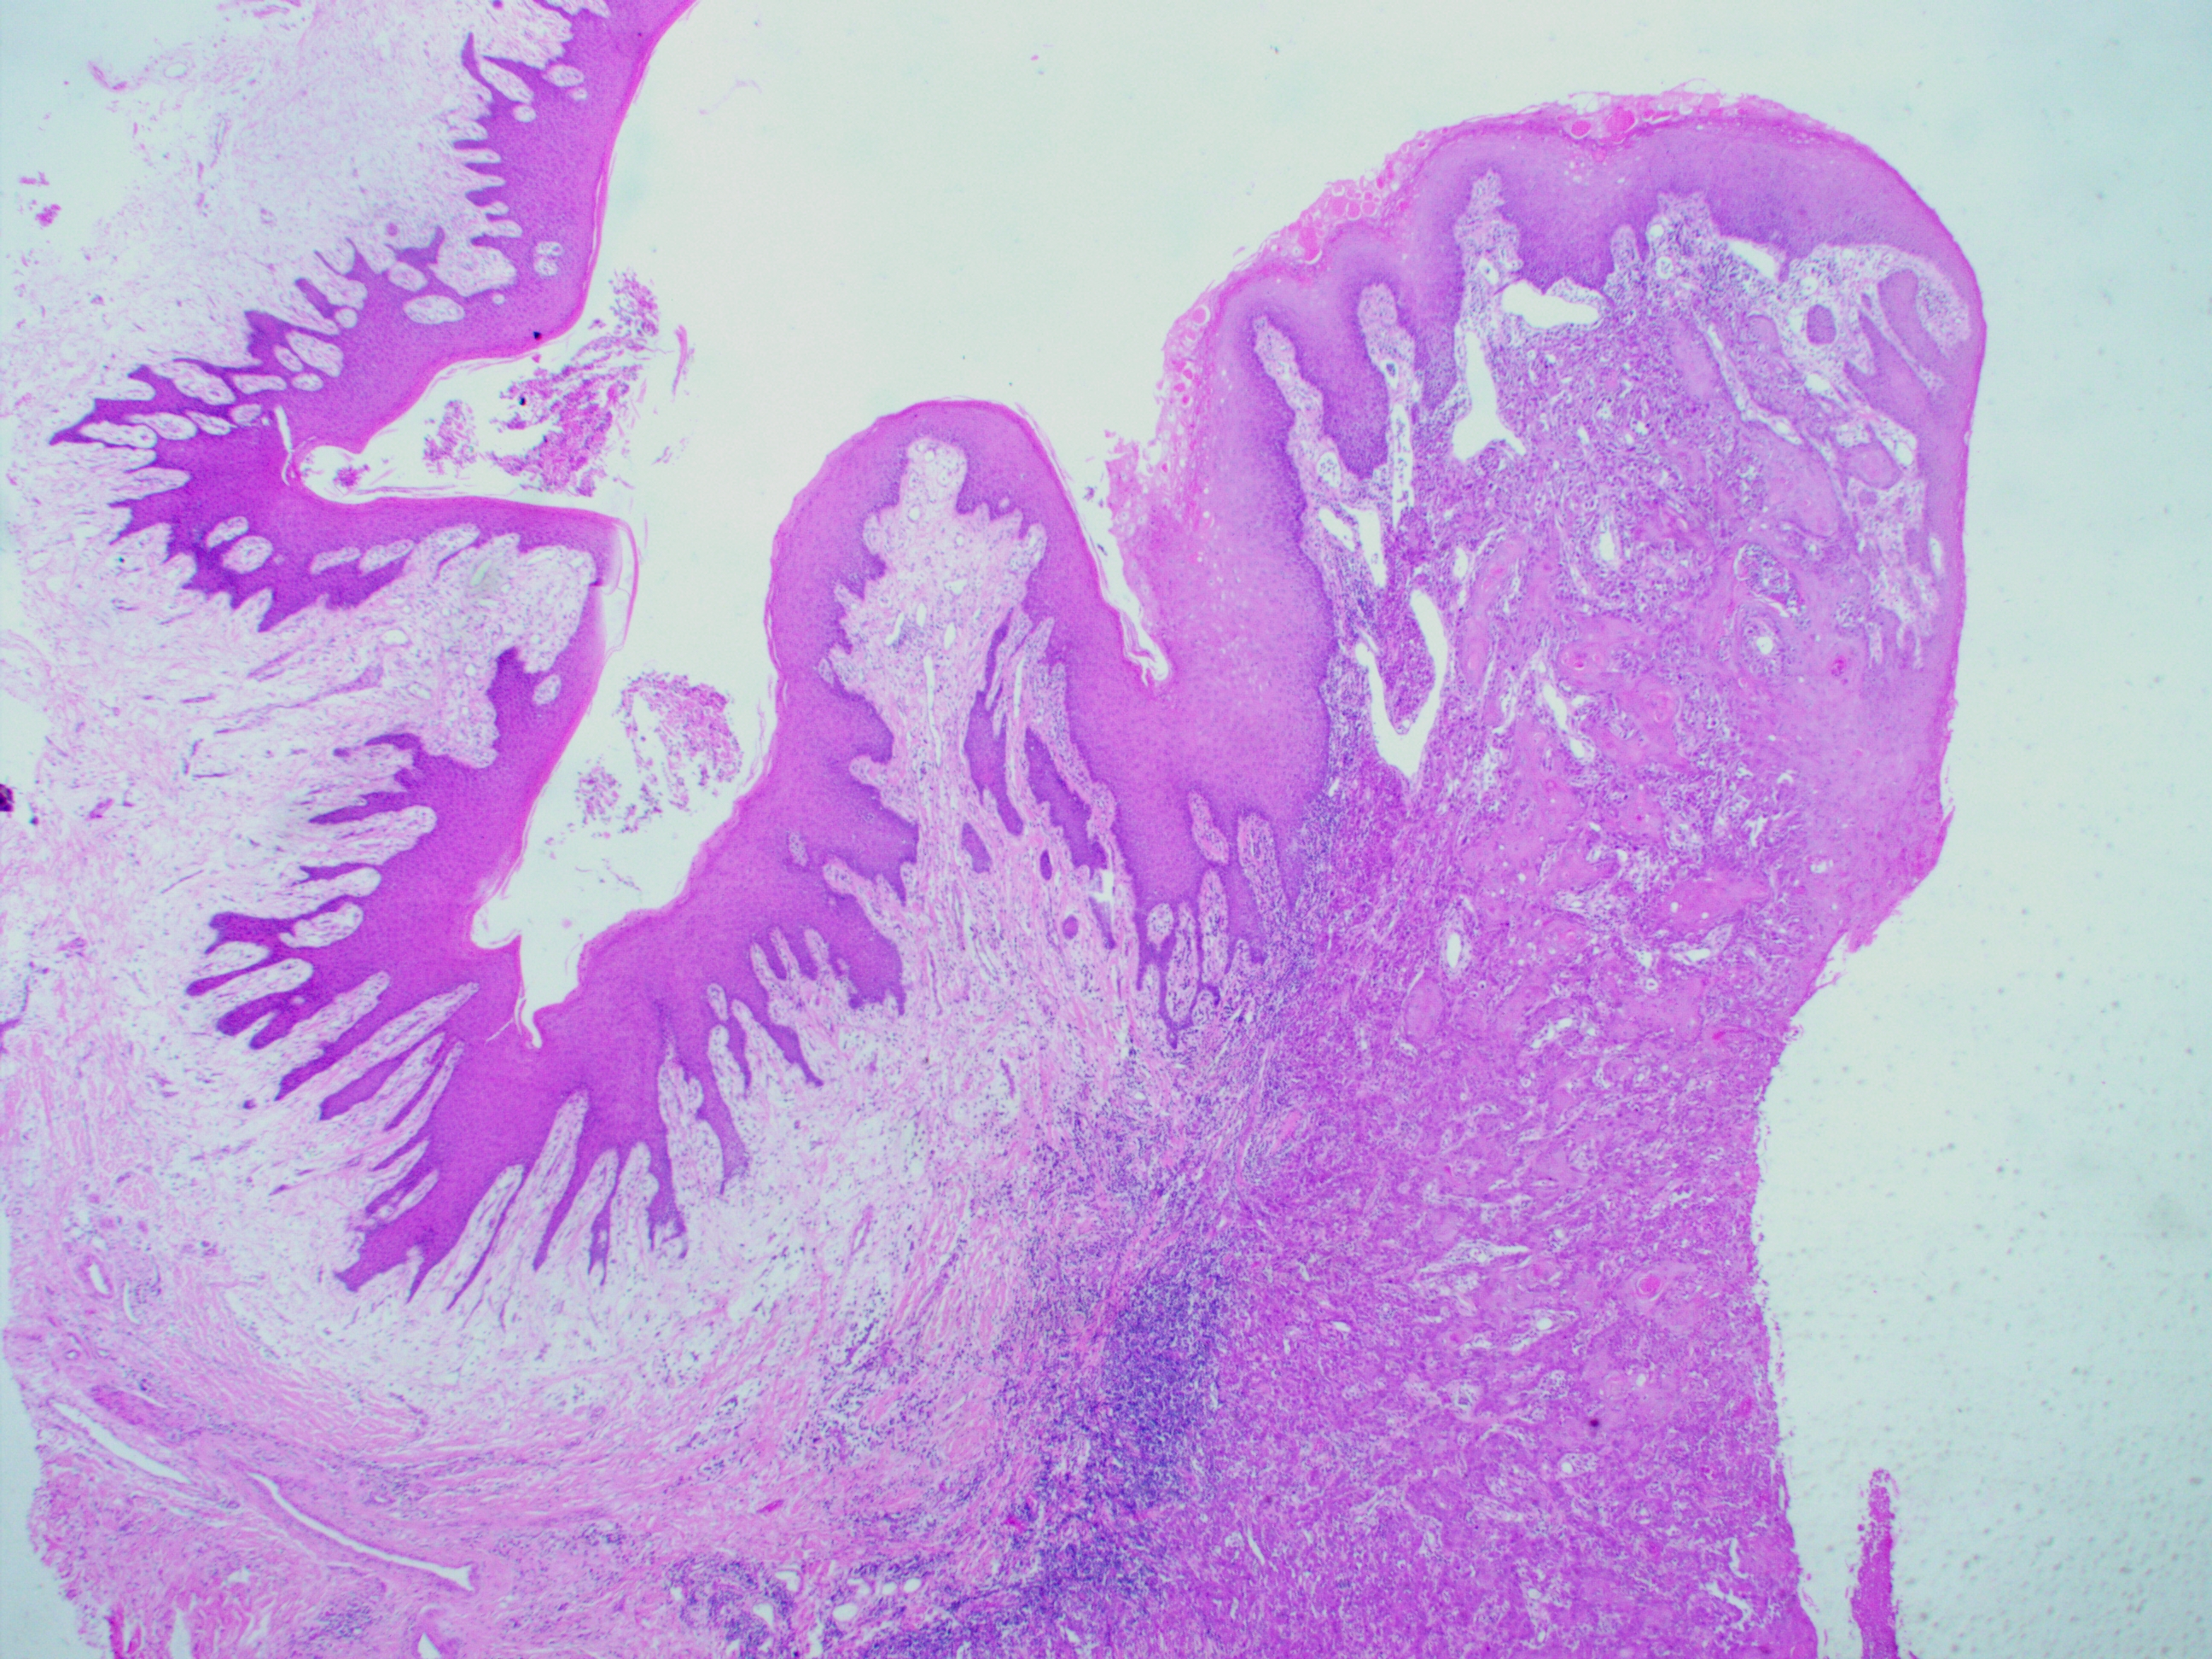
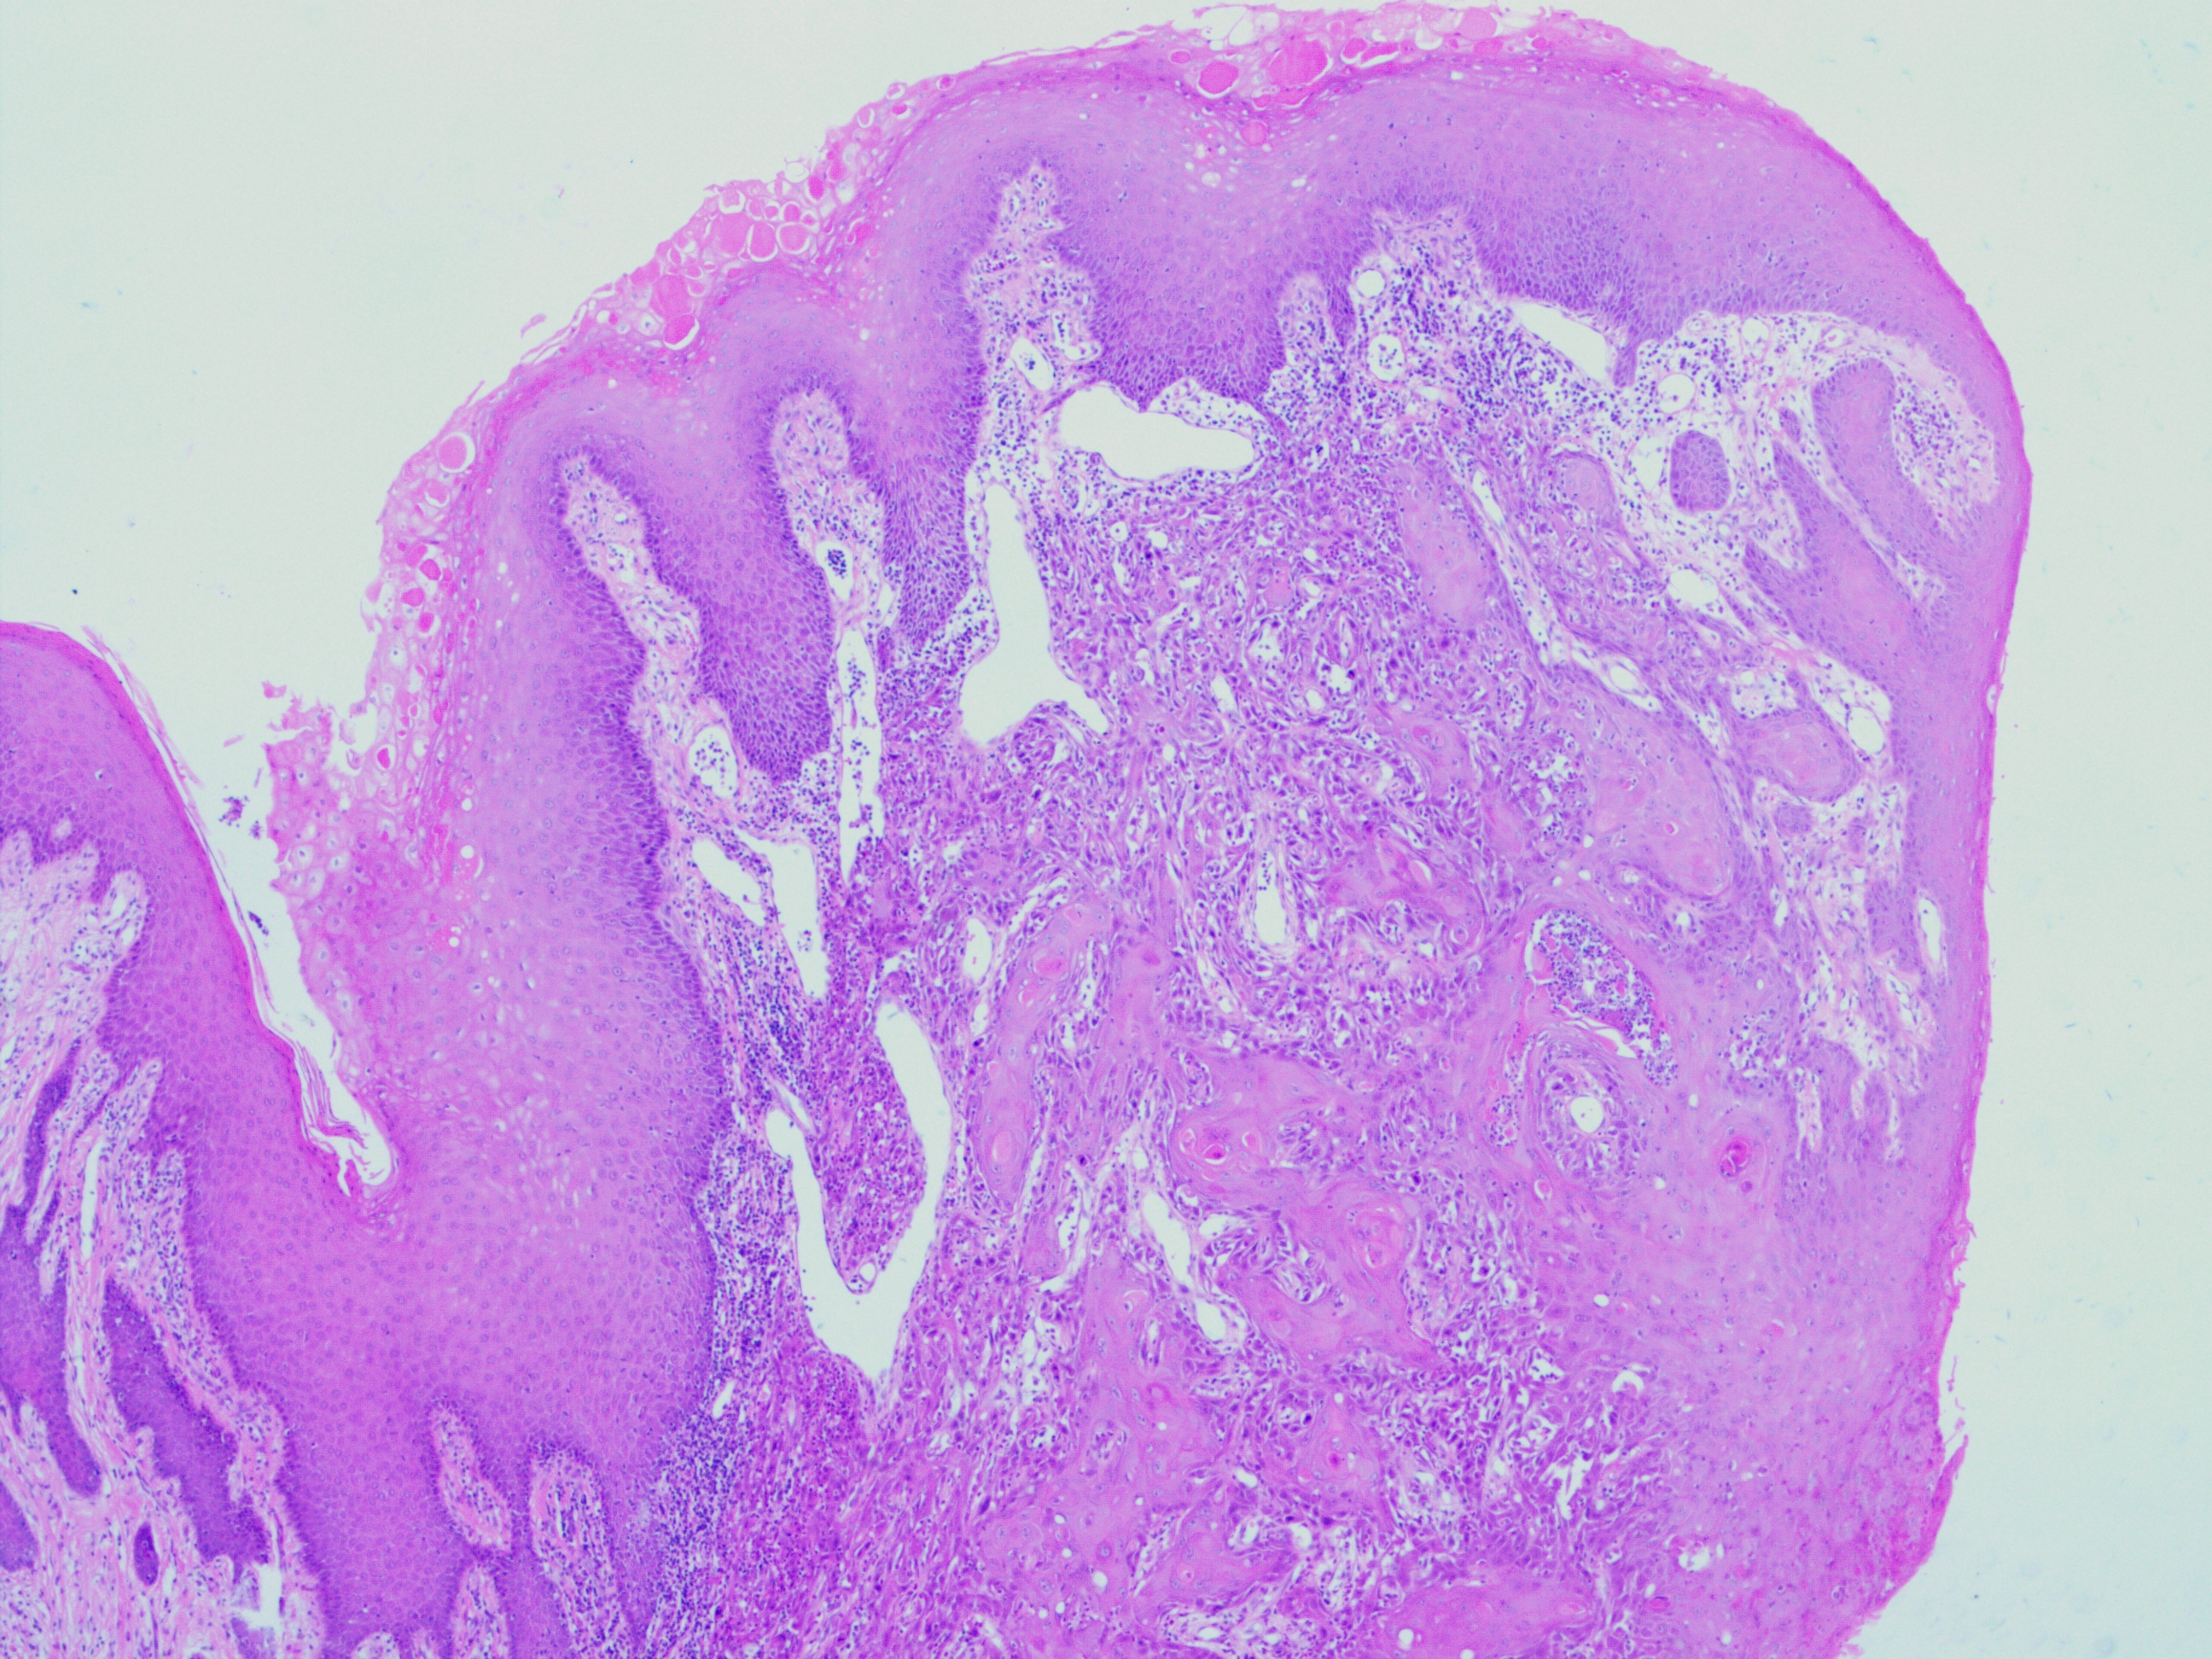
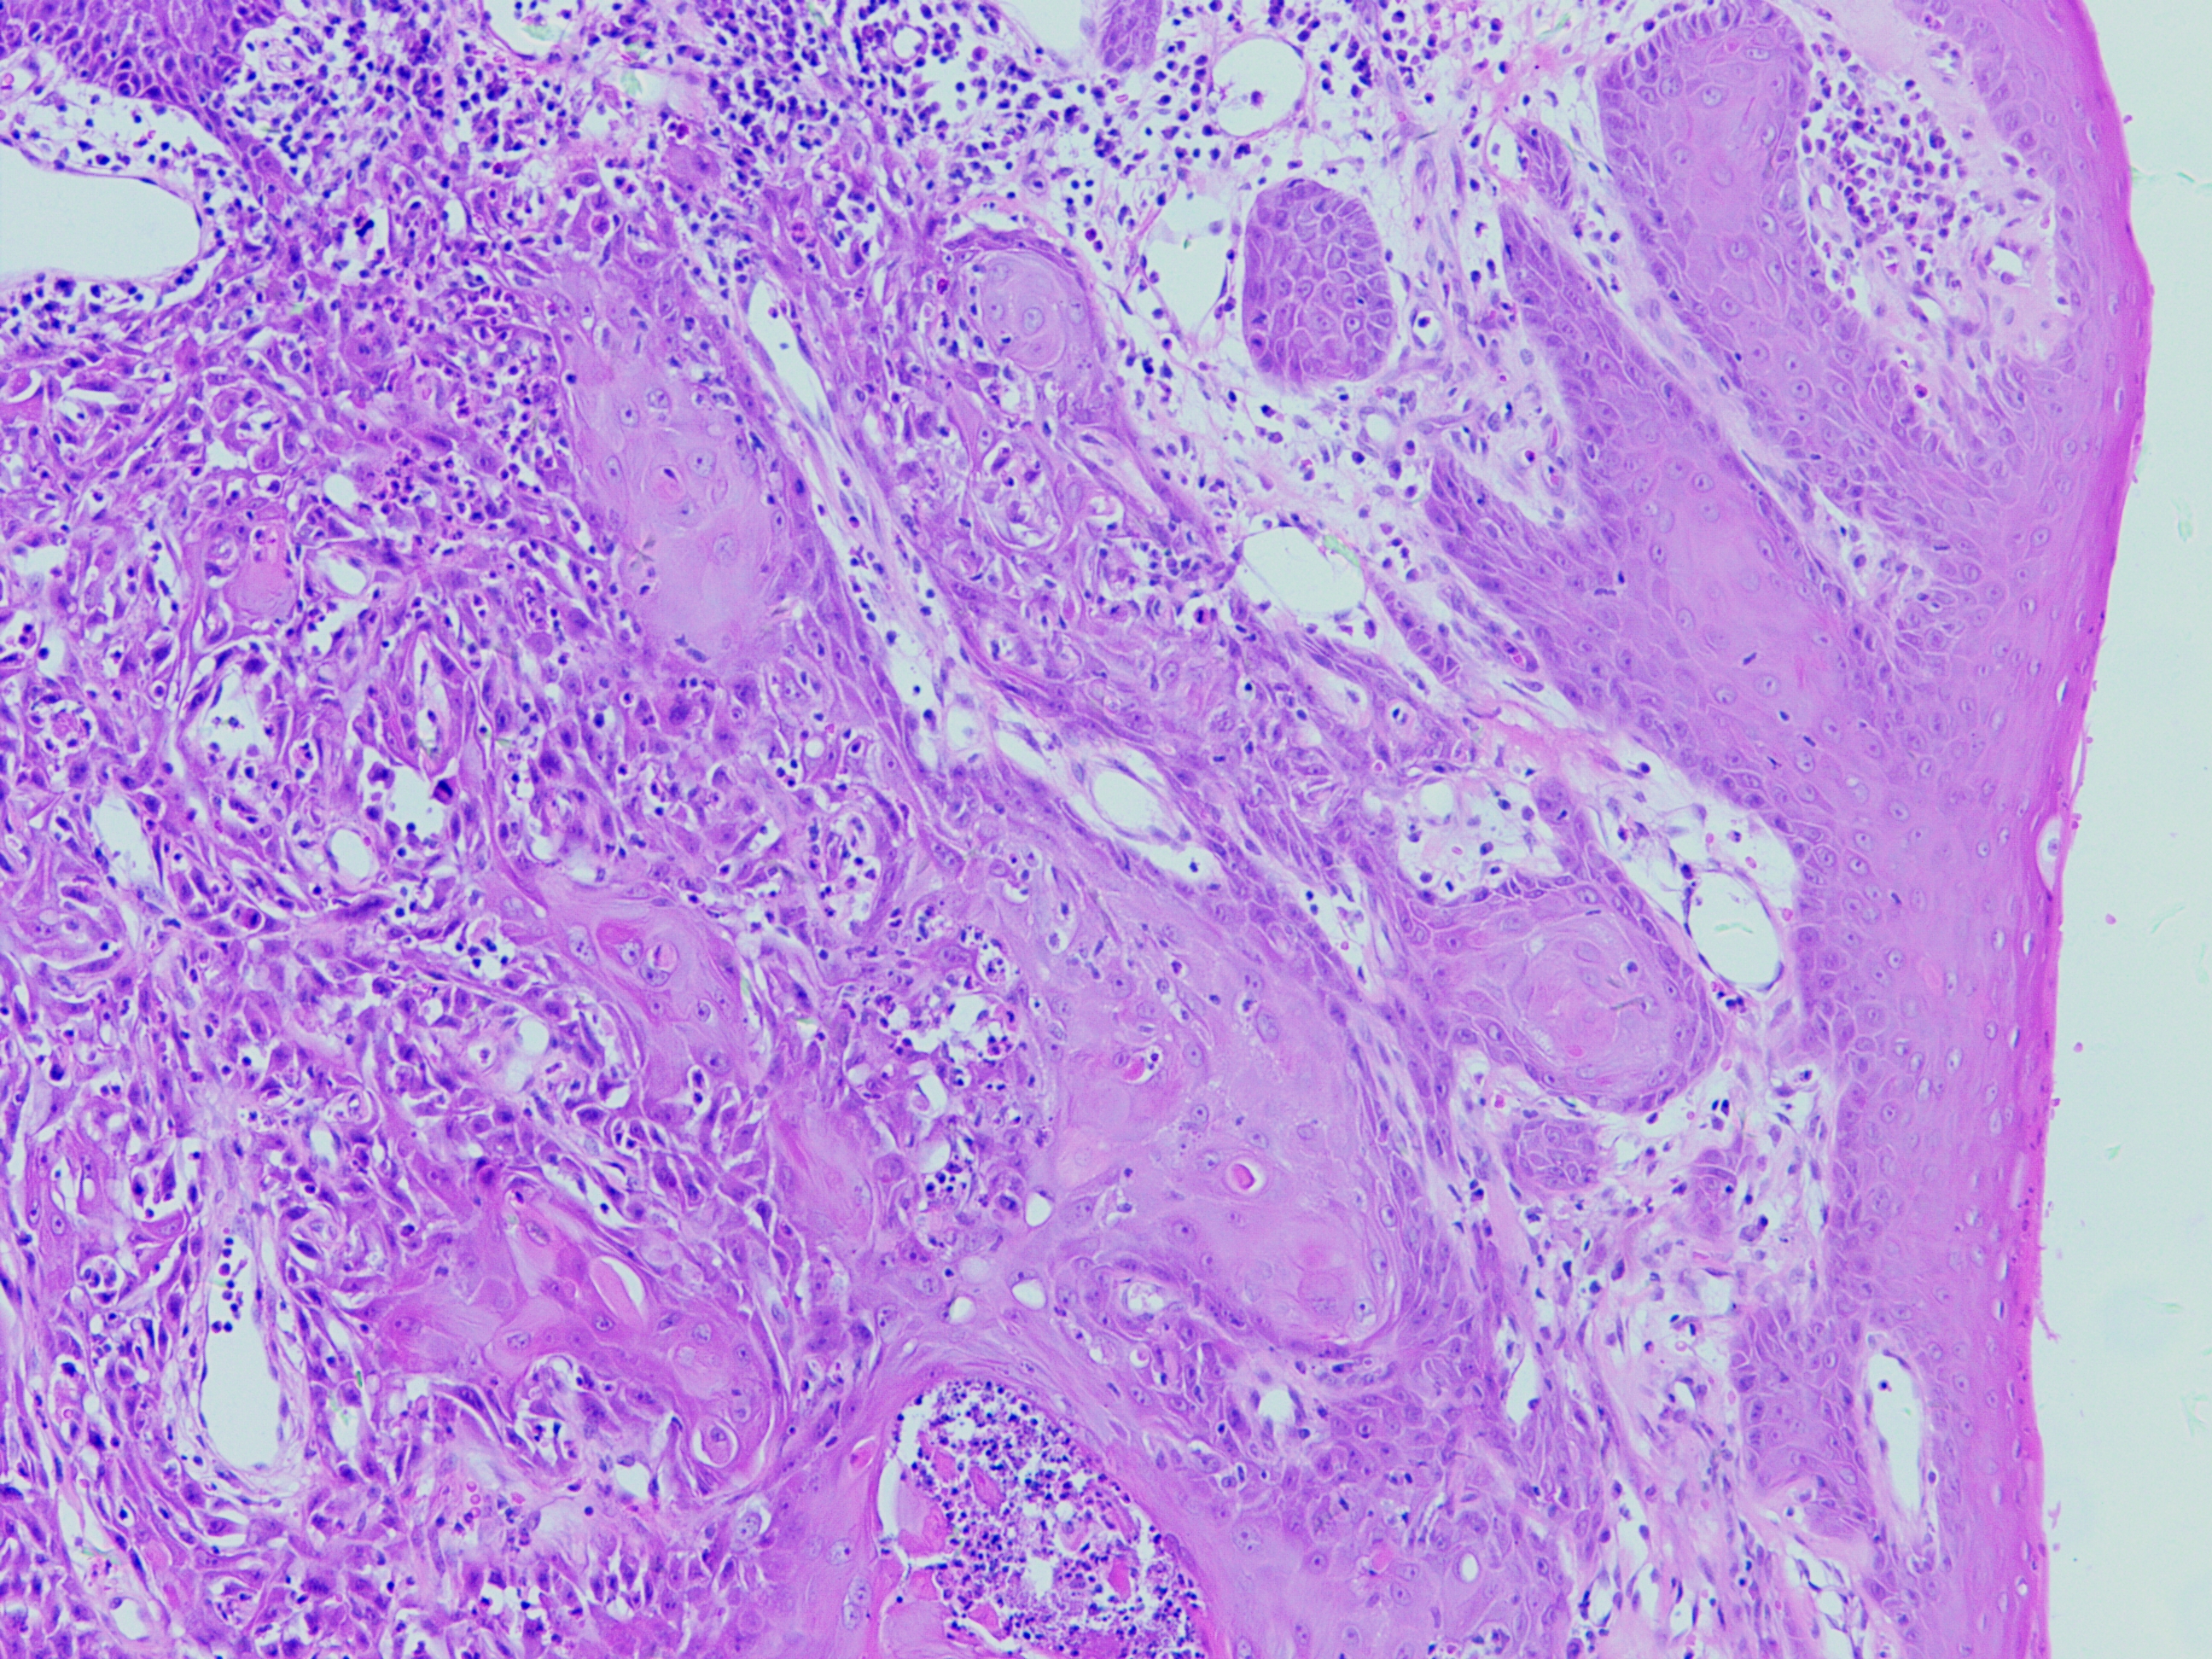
Hematoxylin and eosin section from the gingiva or jaw, with the lesion photographed through the microscope at total magnifications of 20×, 40× and 100×, in that order.
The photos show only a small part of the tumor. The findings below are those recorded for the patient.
The tumor was diagnosed as moderately differentiated oral squamous cell carcinoma. The record notes lymph node metastasis. There is no record of vascular invasion or perineural invasion. The surgical margin was negative.